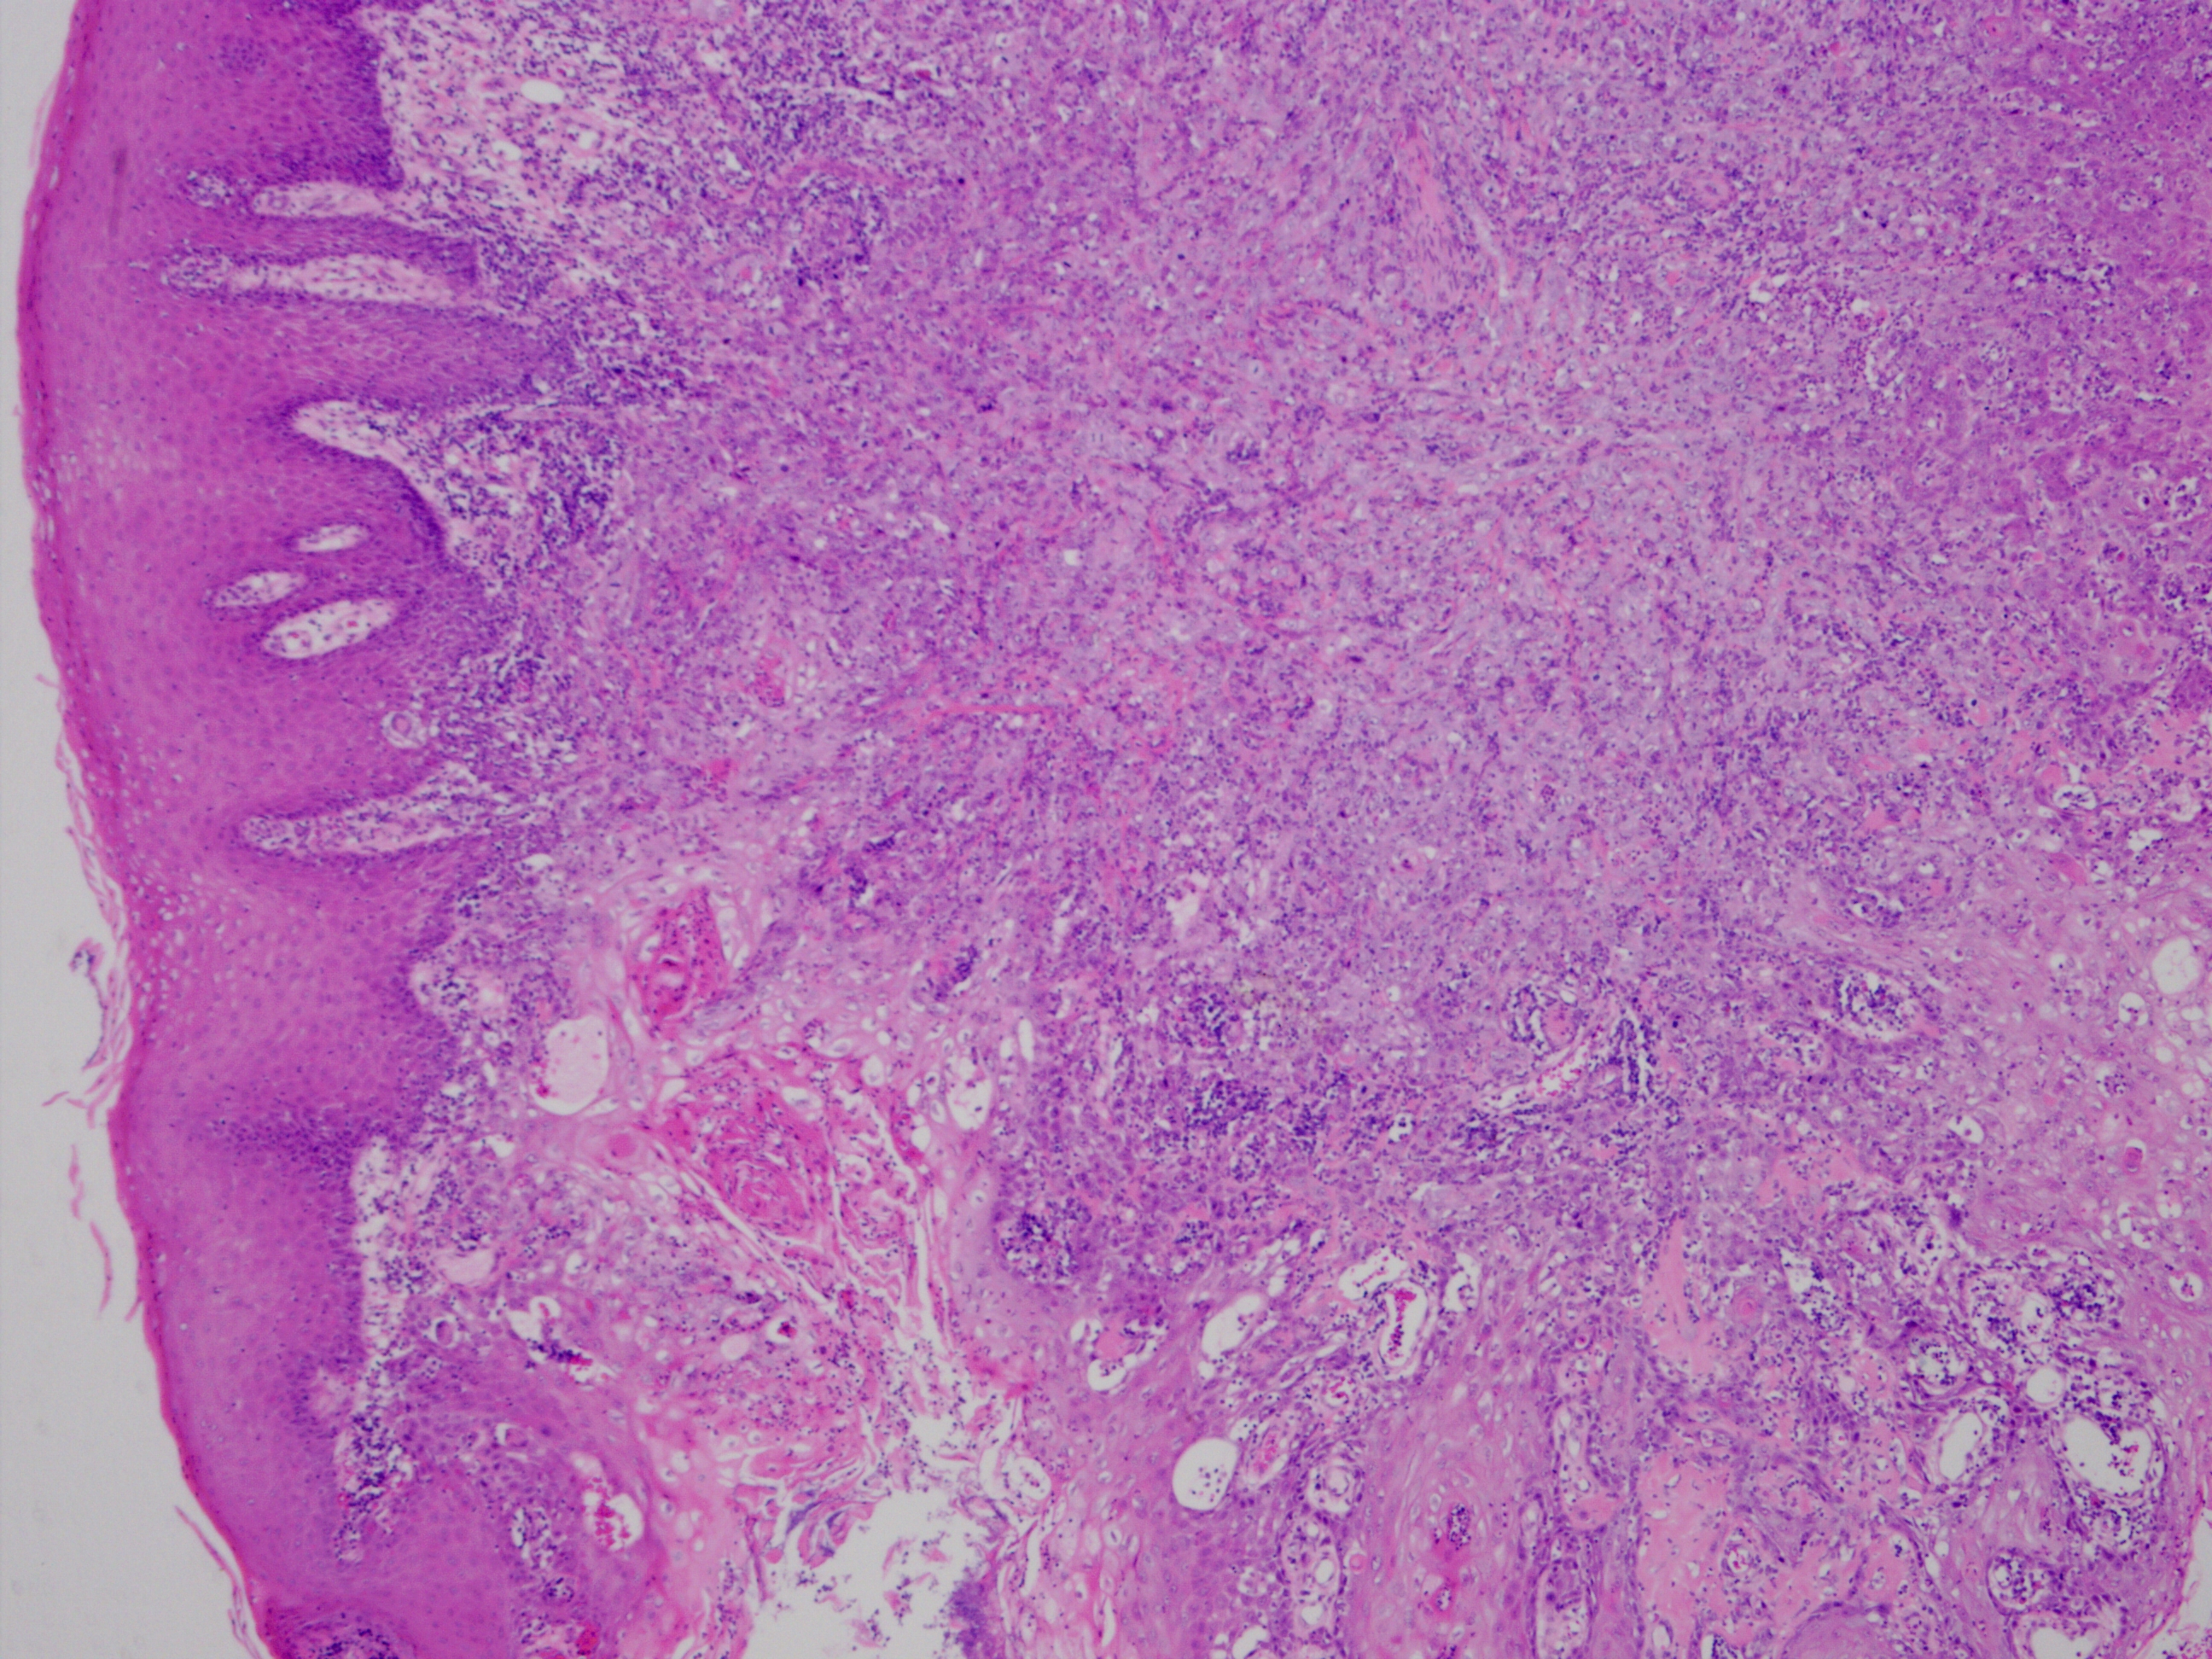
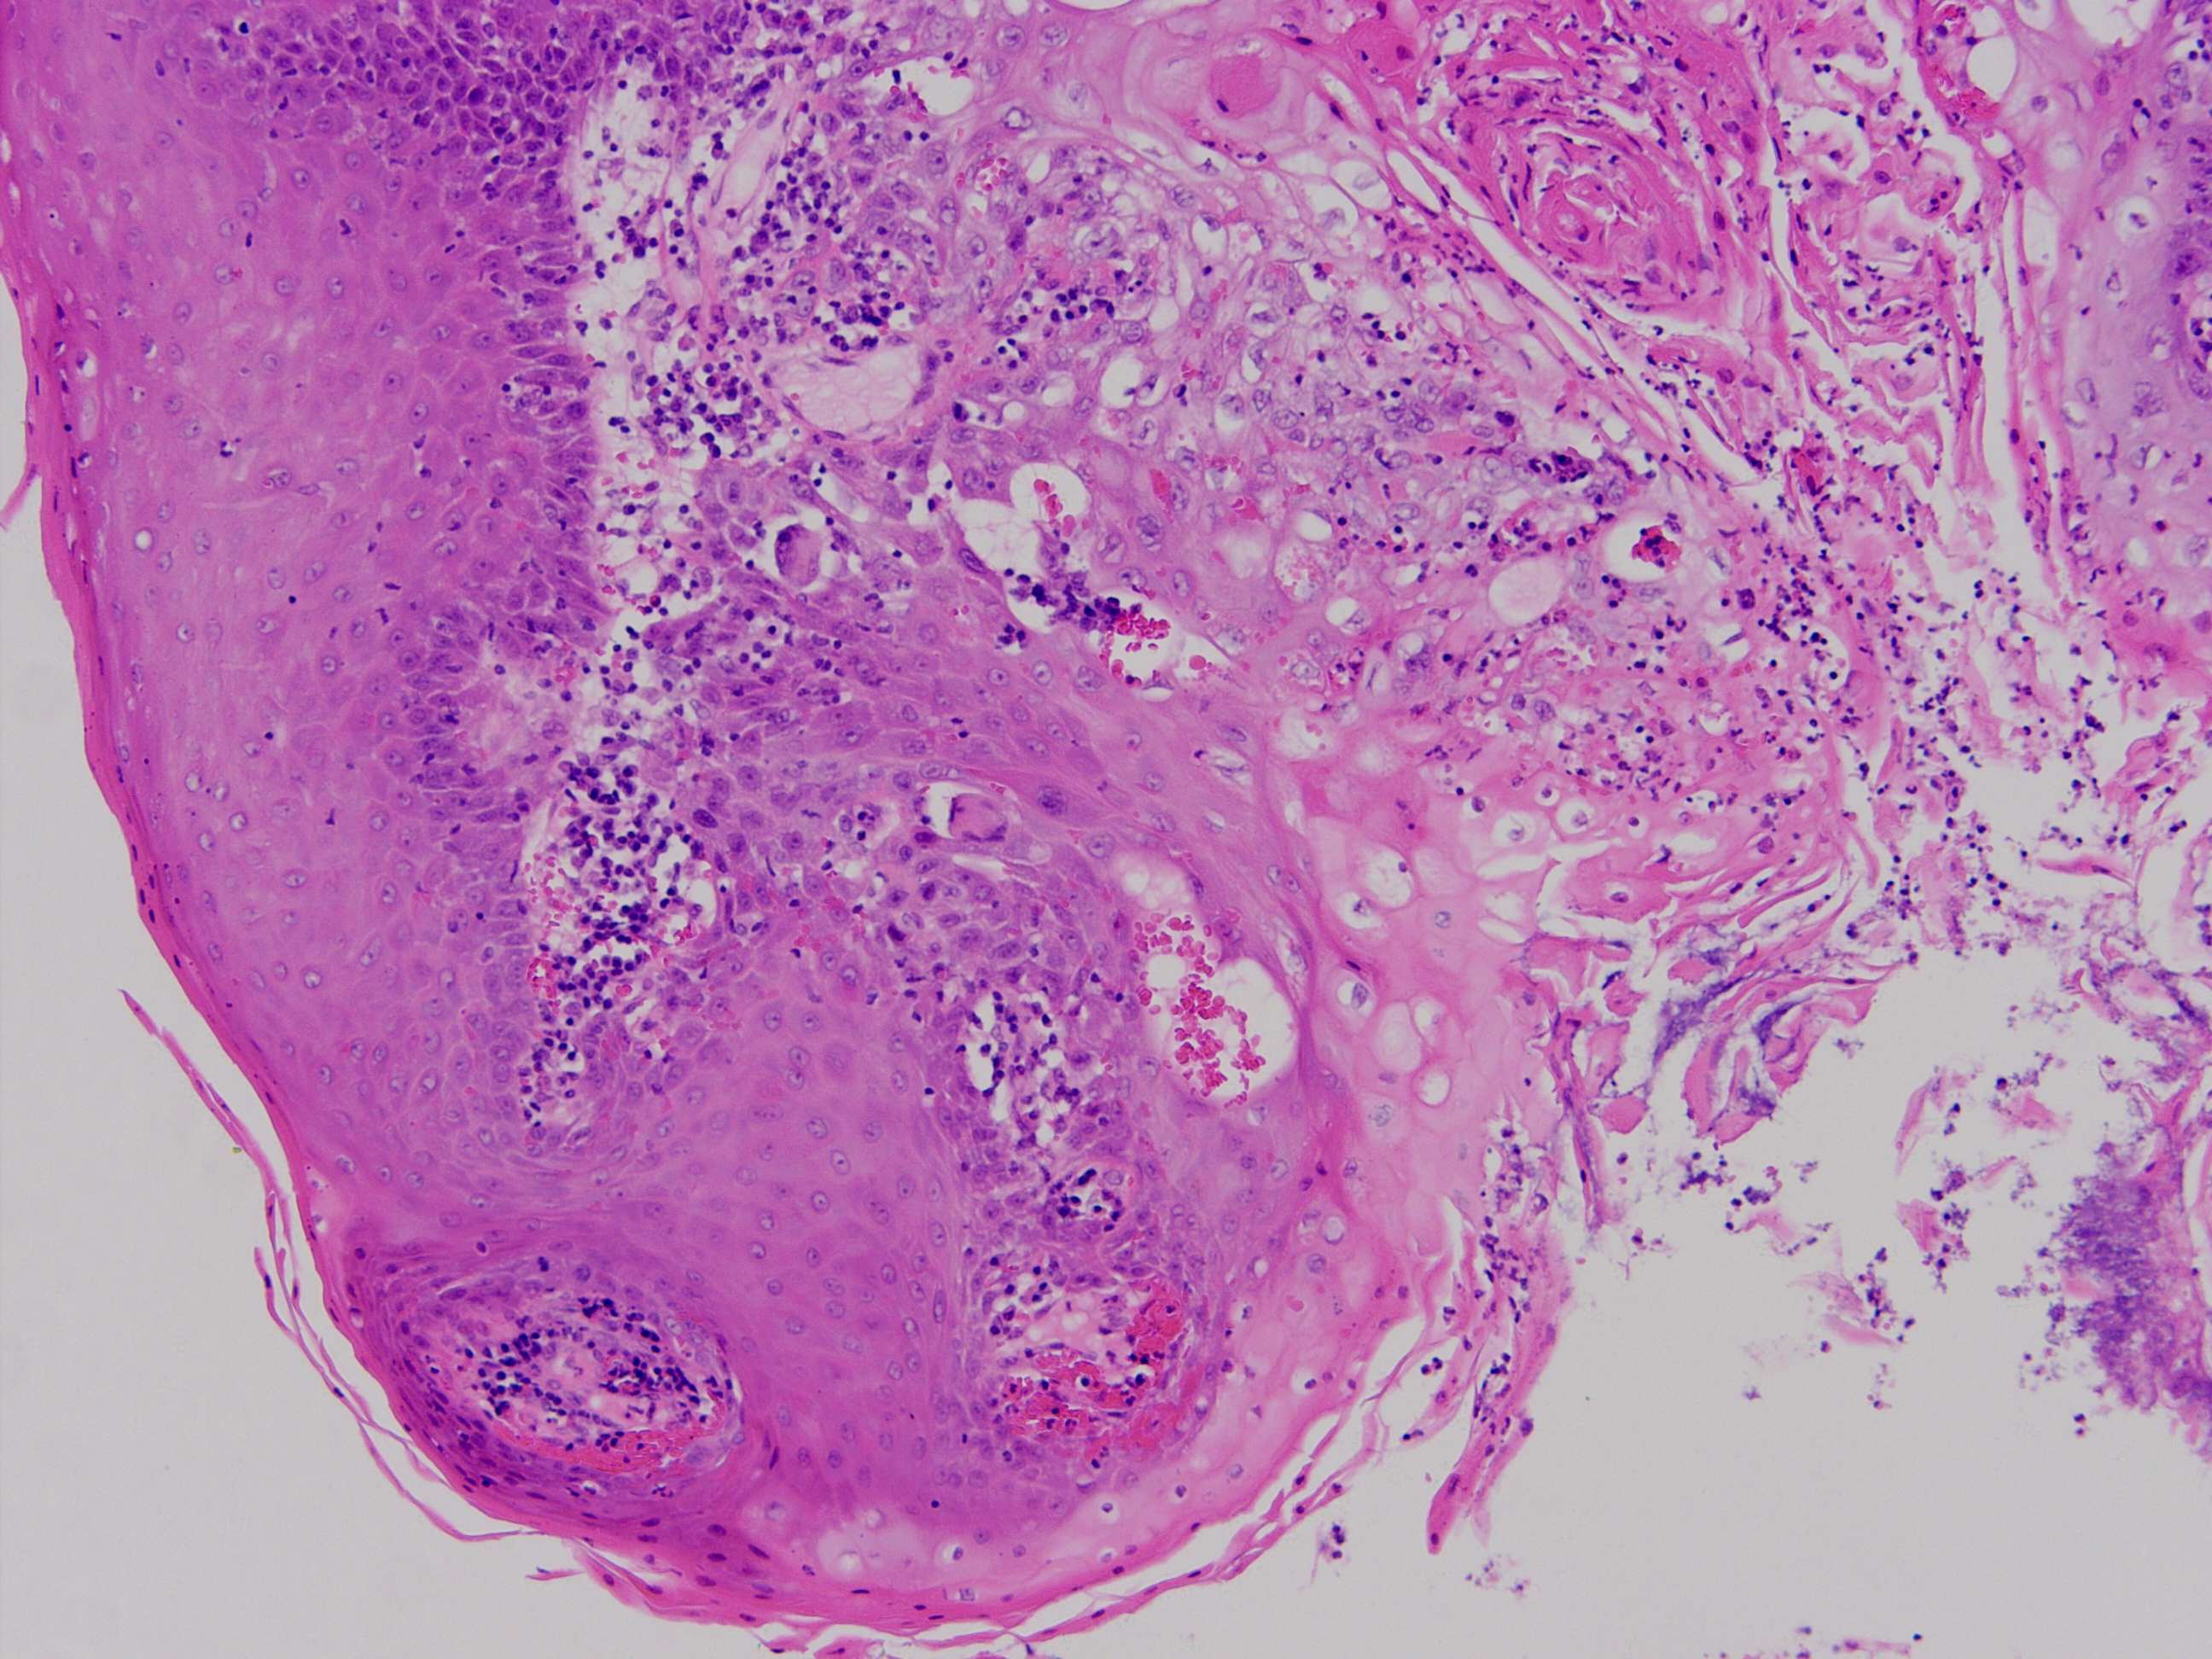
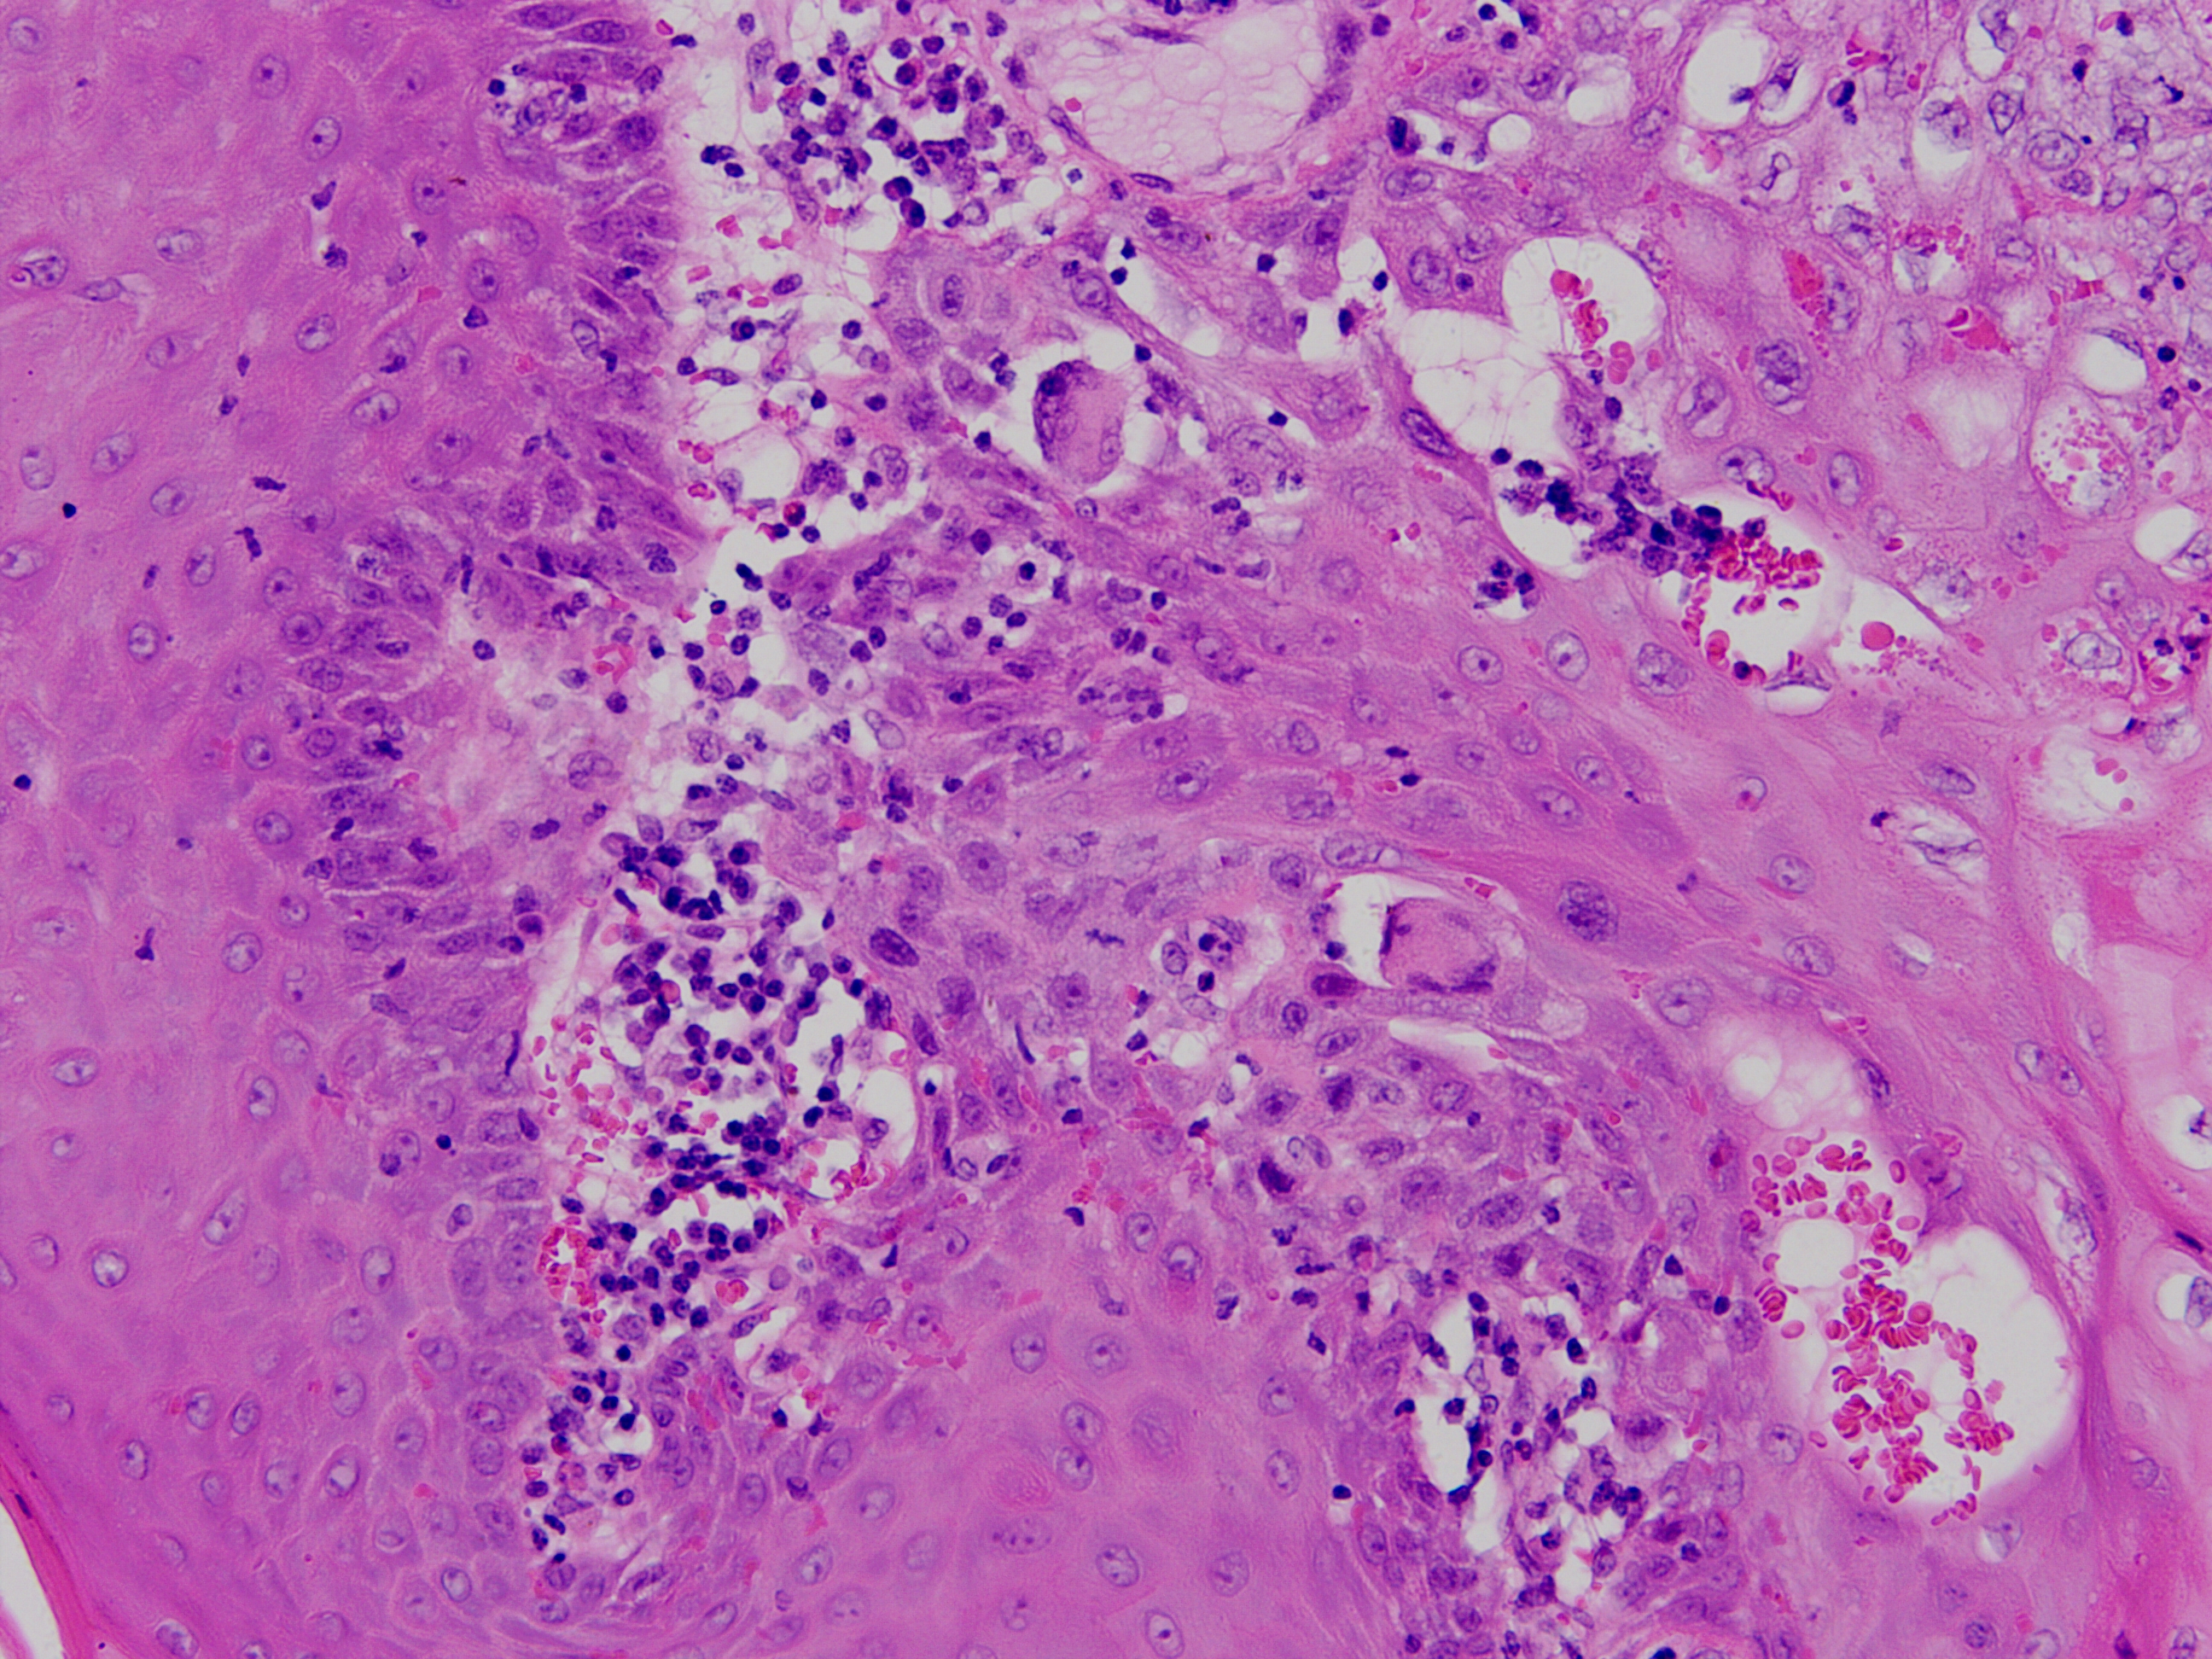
Three microscope photos at original magnifications of x40, x100 and x200, in that order: a lesion removed from the tongue, stained with H&E, showing the lesion.
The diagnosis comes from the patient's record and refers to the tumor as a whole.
The patient's tumor was reported as squamous cell carcinoma (SCC).